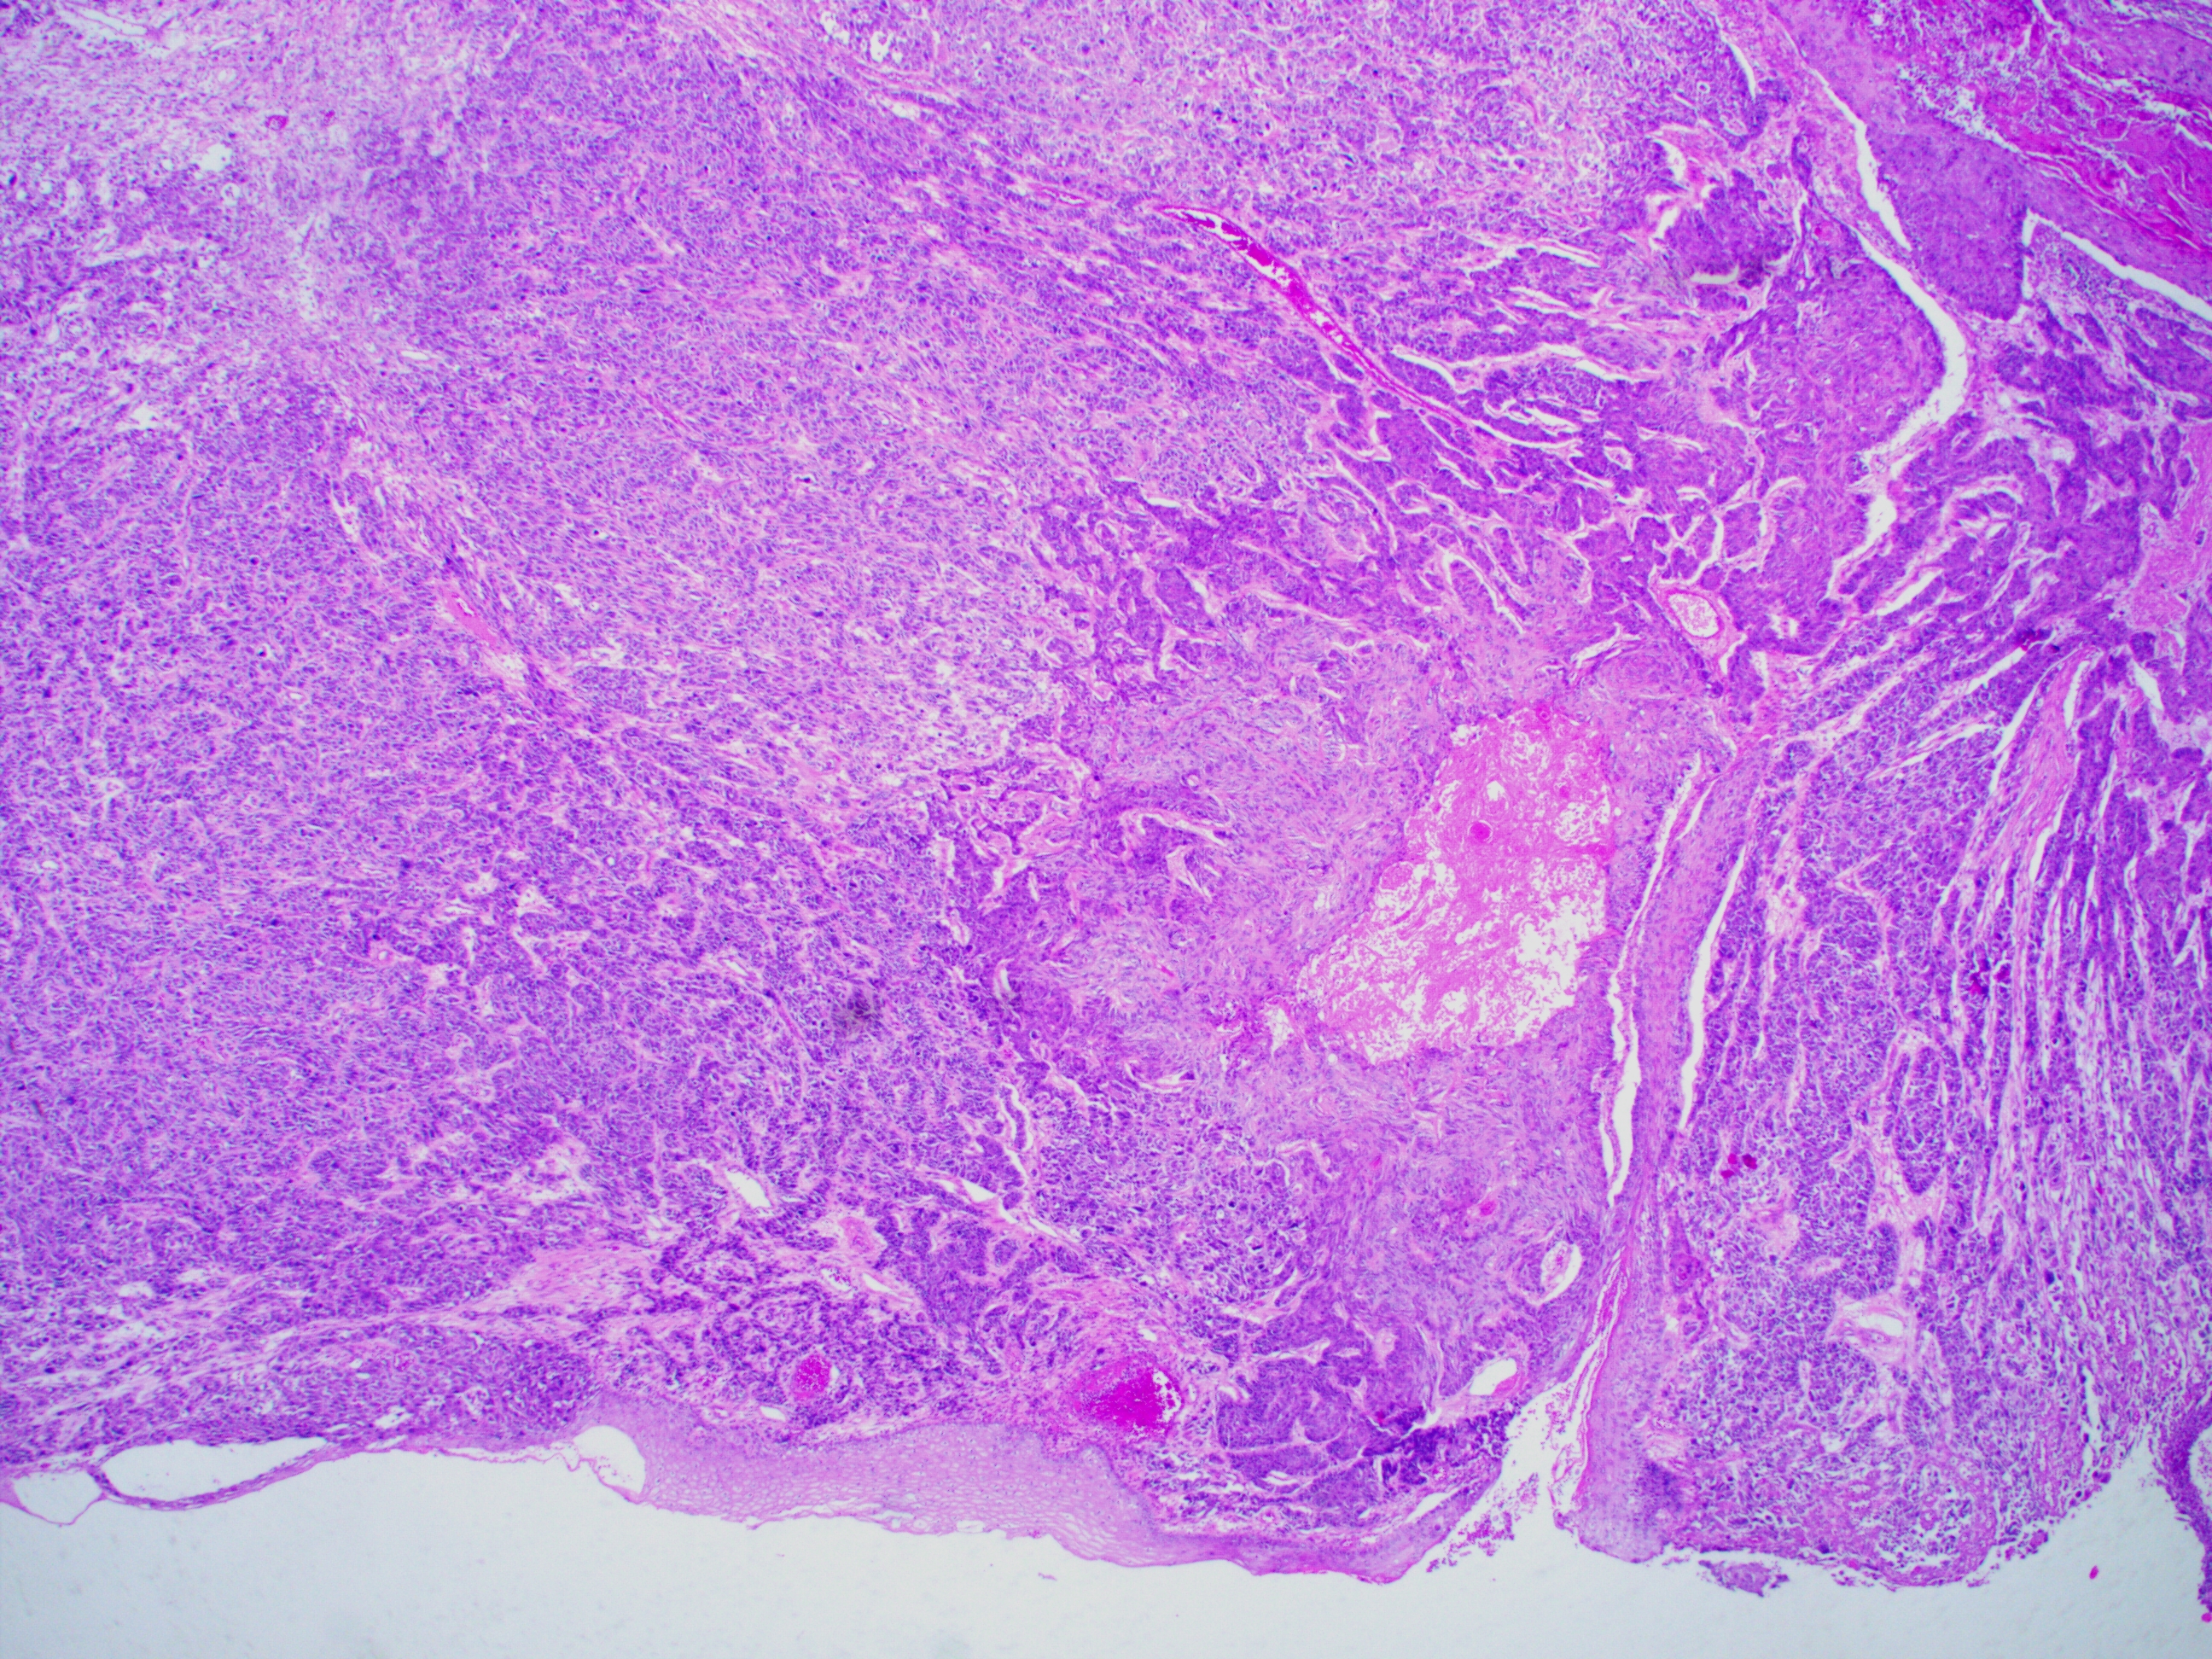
View 1: ×20.
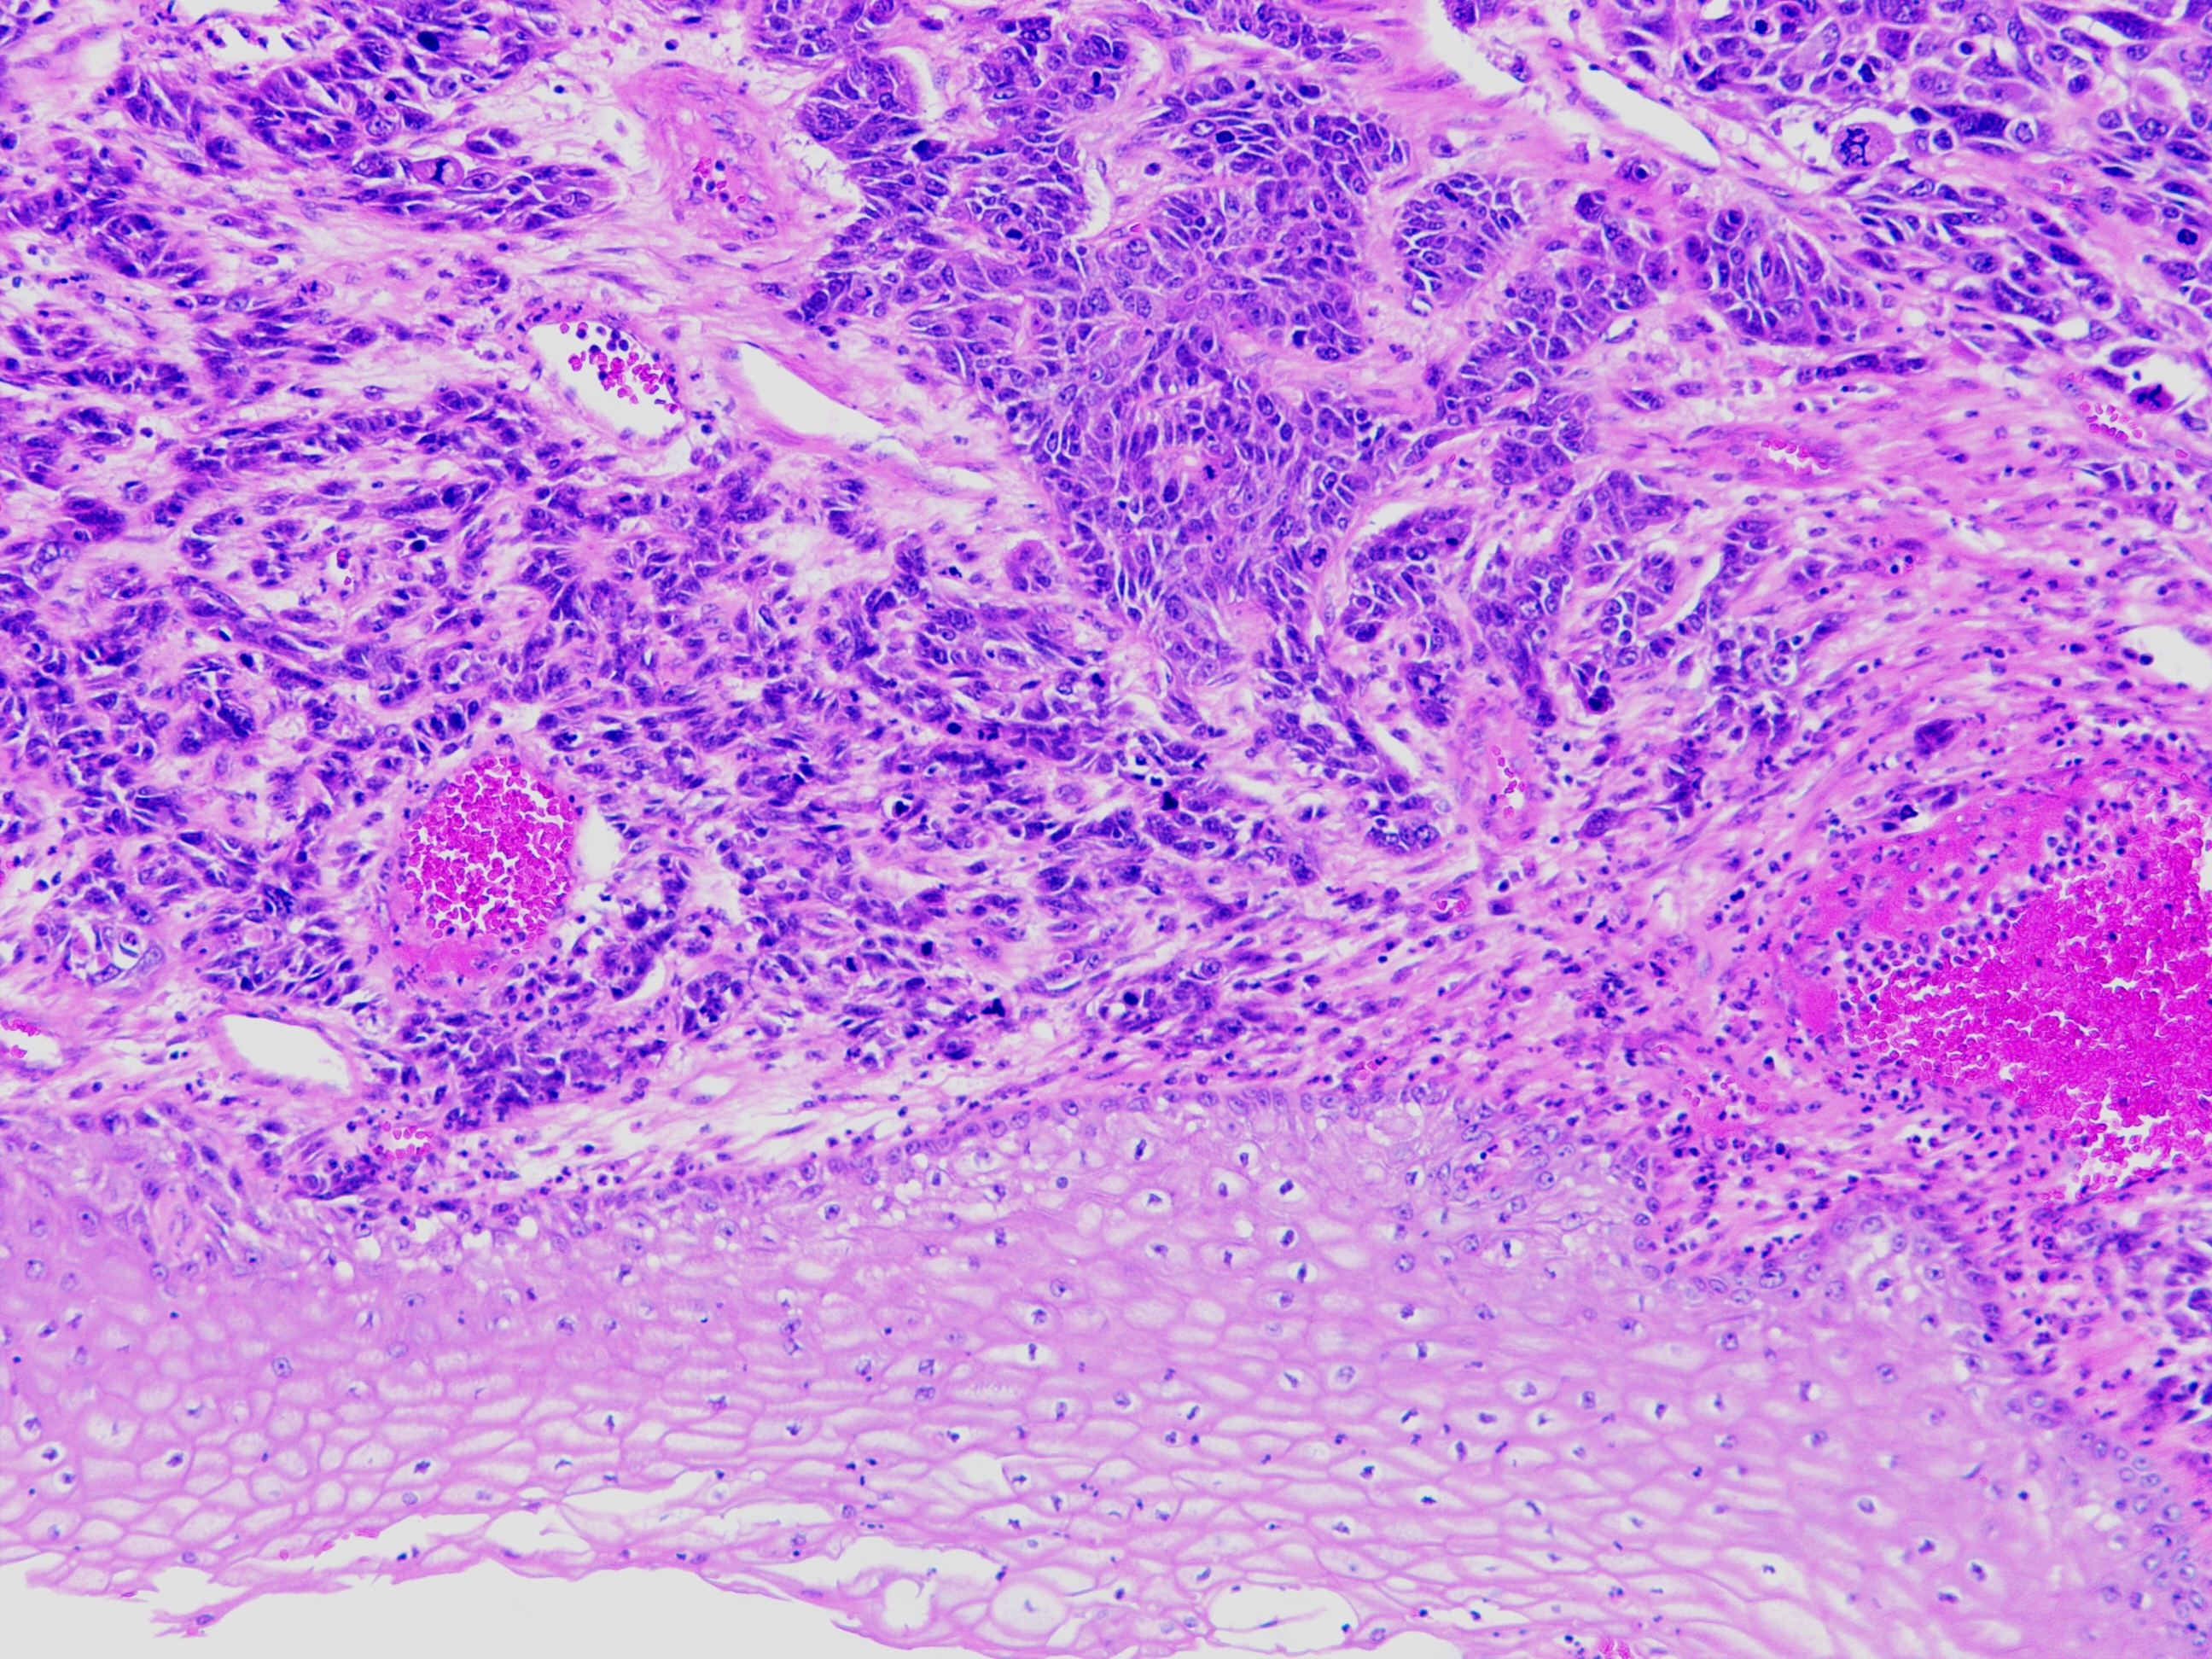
View 2: ×100.
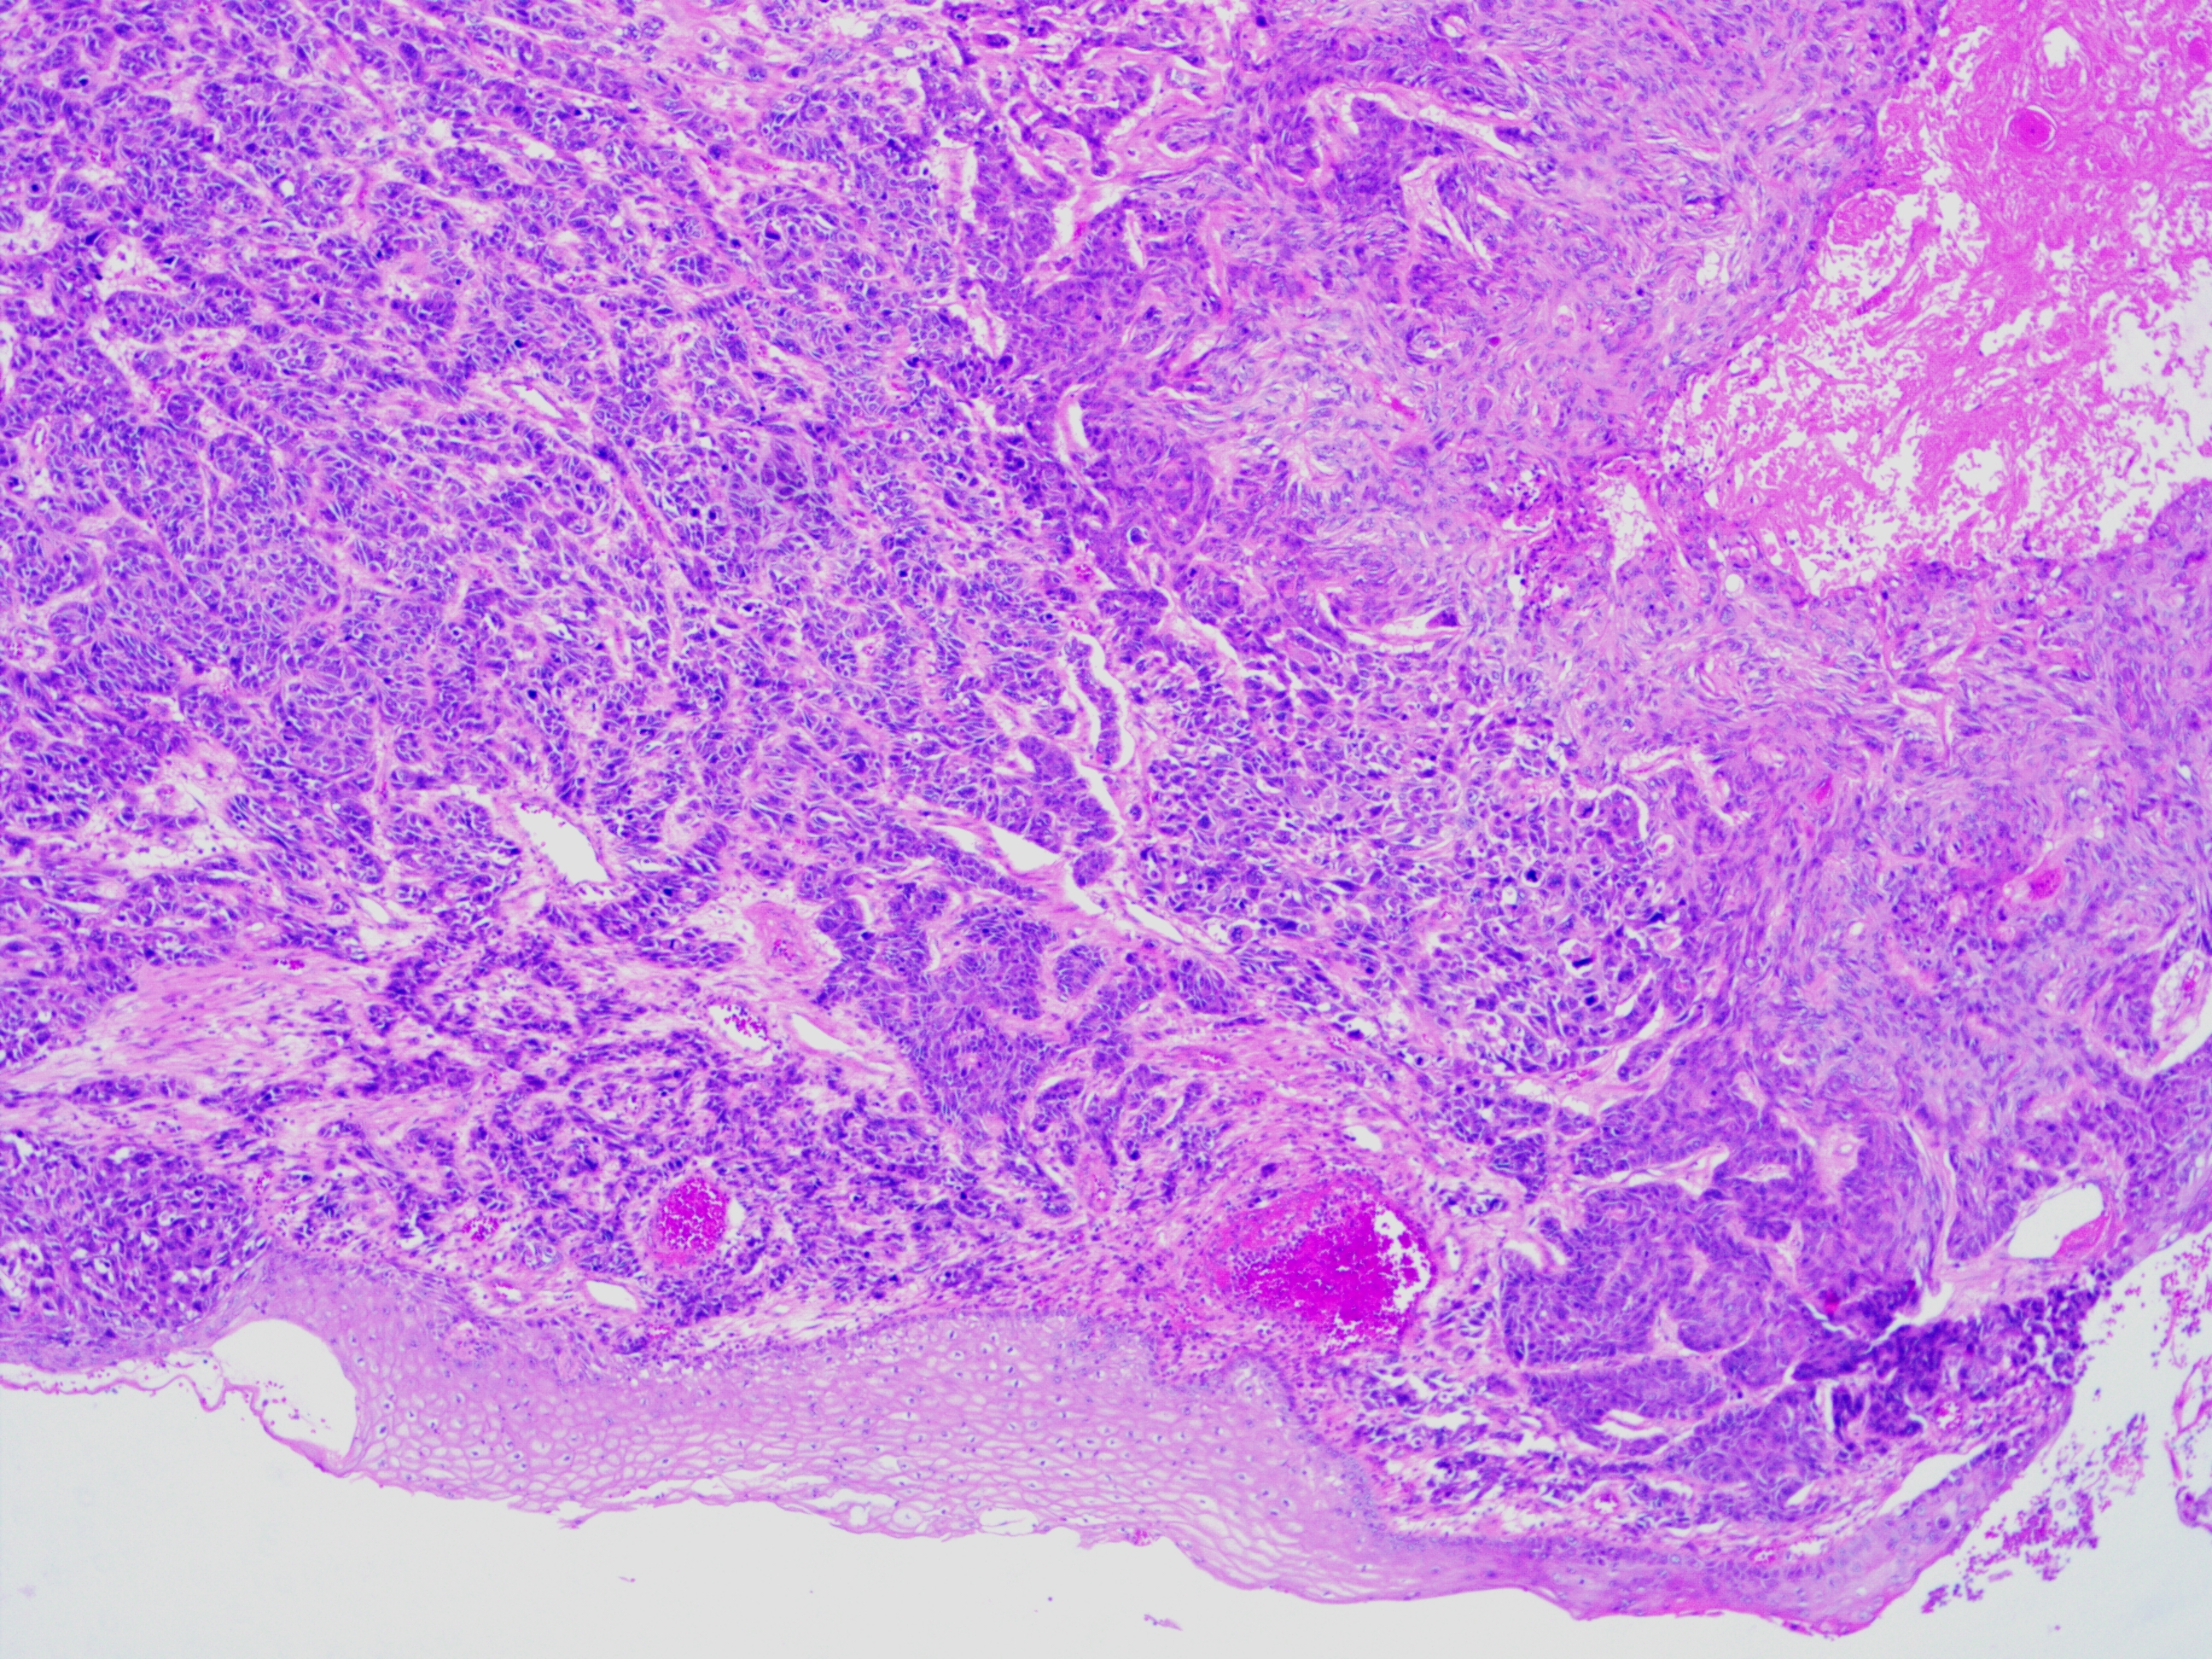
View 3: ×40.
Histology of a lesion of the mouth or throat (H&E). The pathologist photographed the tumor.
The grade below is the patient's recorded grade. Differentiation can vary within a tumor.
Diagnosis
Moderately differentiated squamous cell carcinoma.